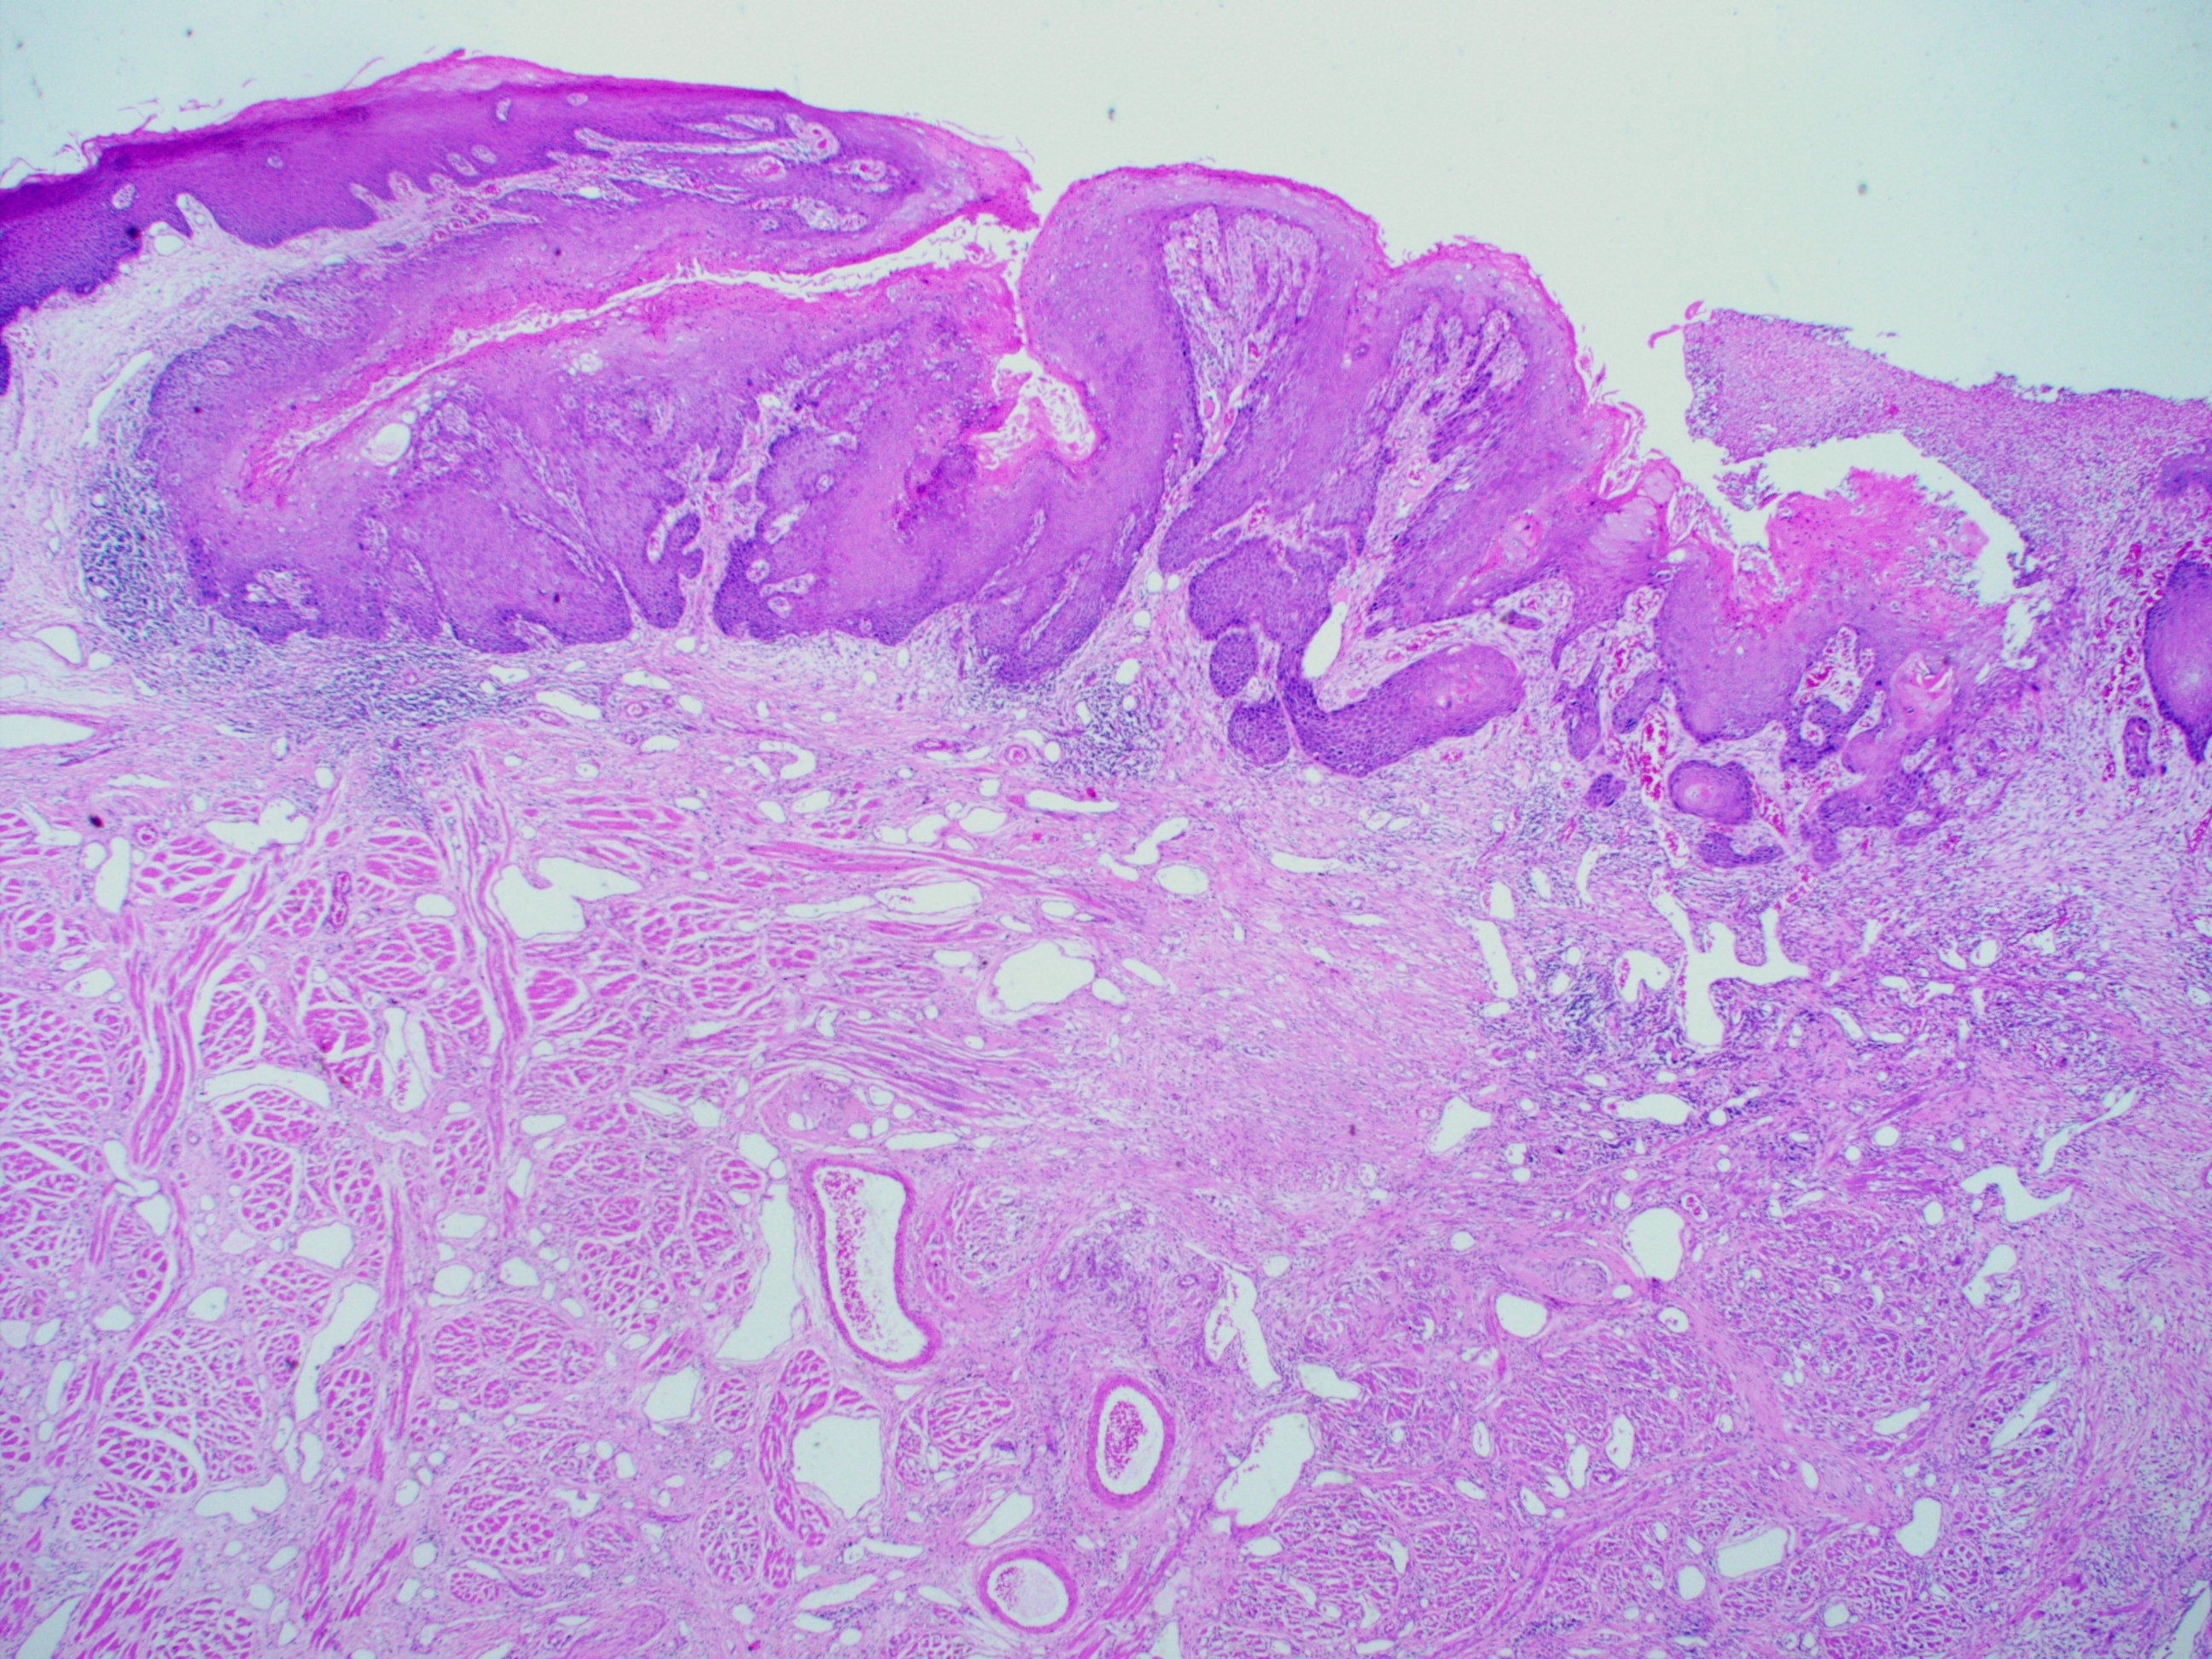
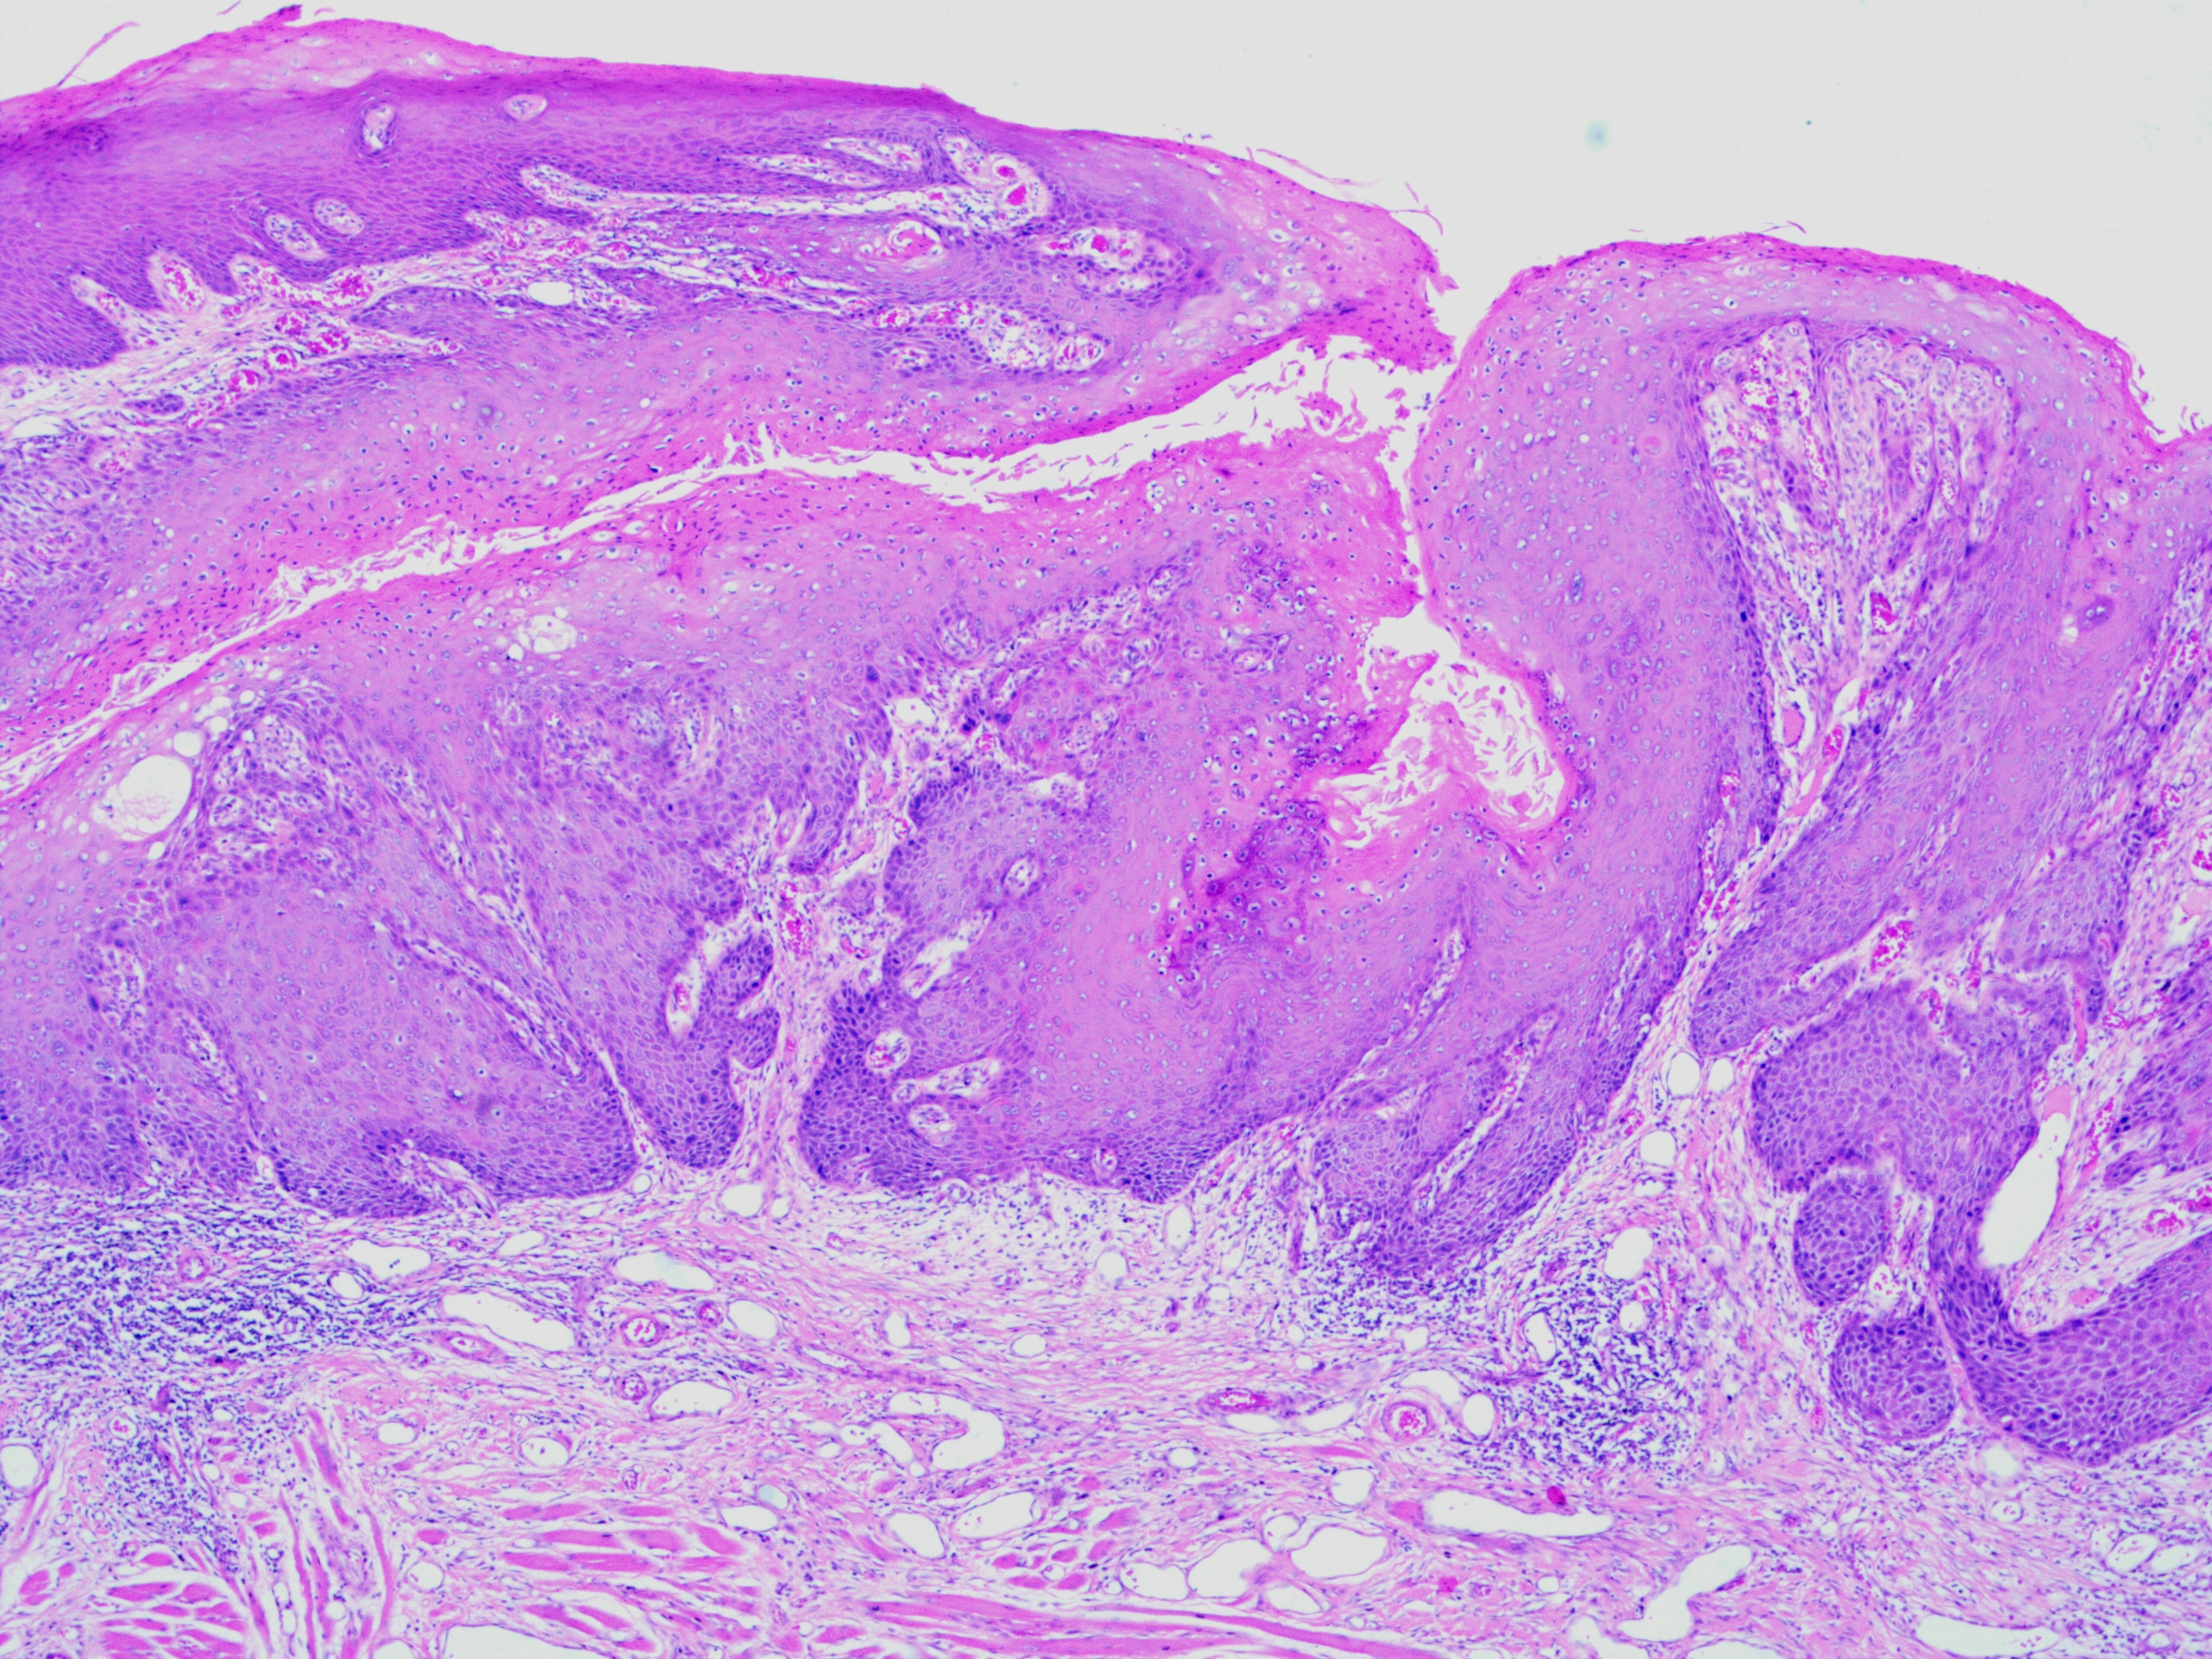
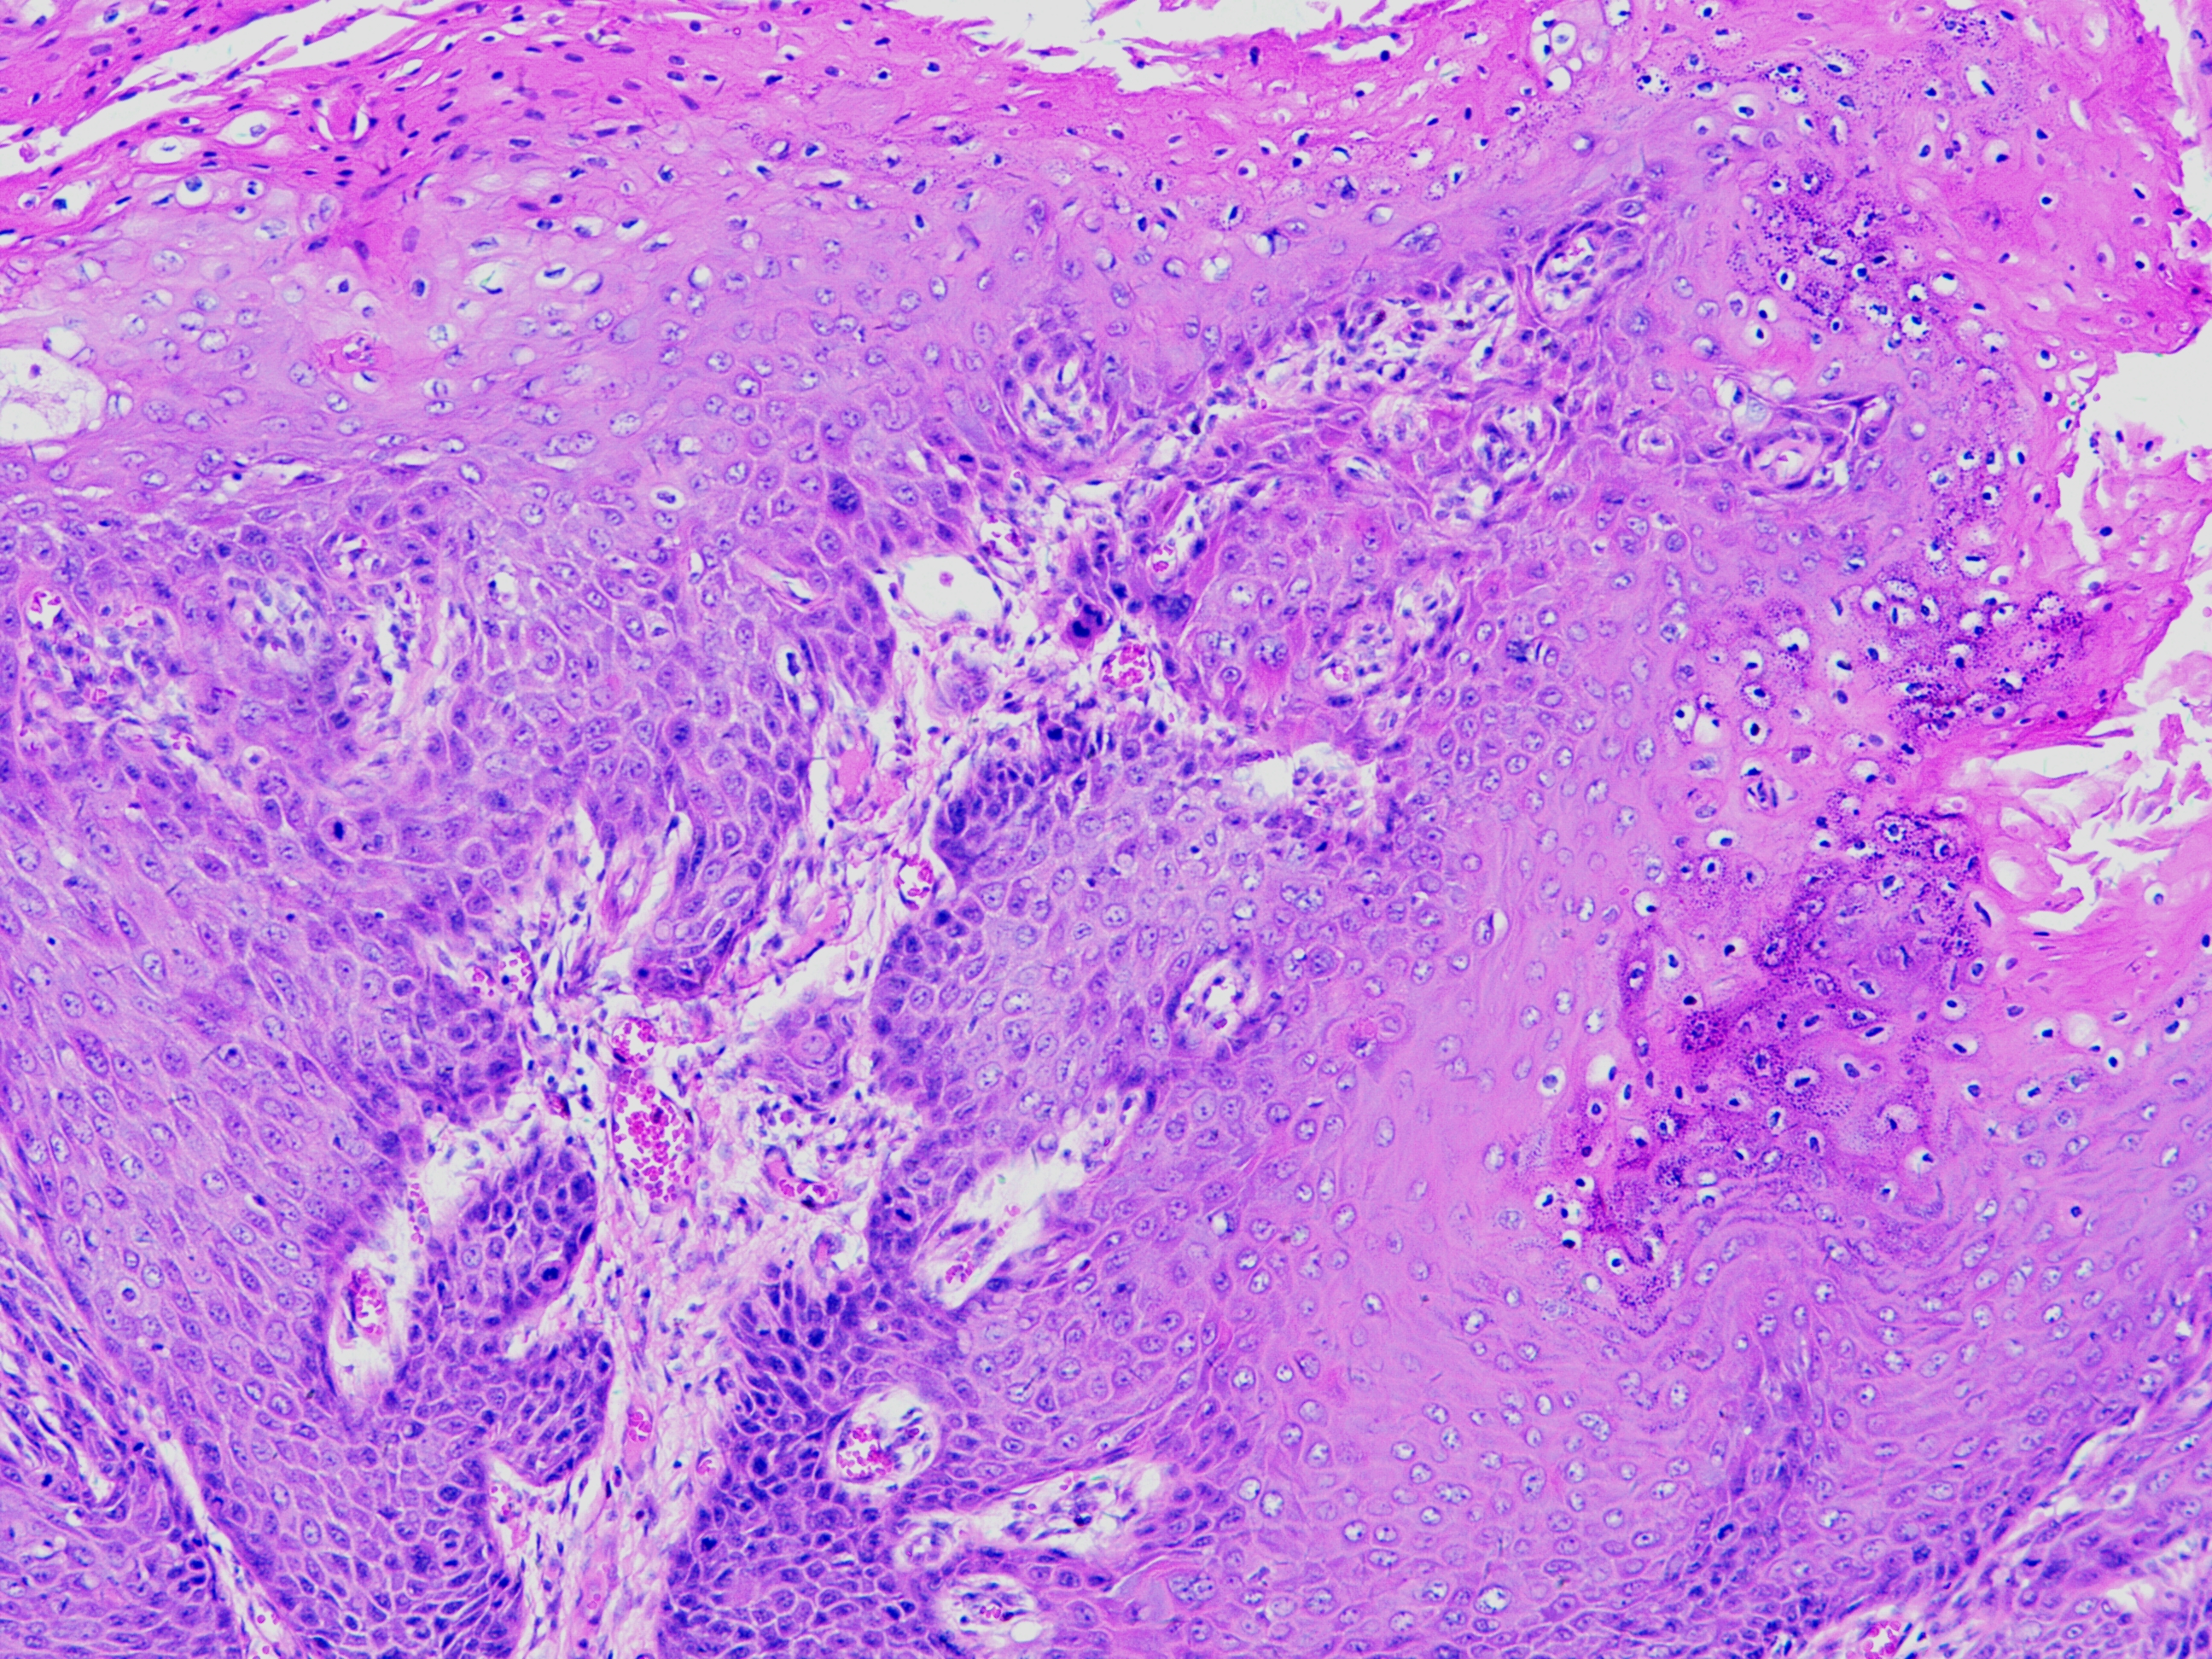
Light microscopy, hematoxylin and eosin stain, tissue from the tongue. In view is the tumor using 2x, 4x and 10x objectives, in that order.
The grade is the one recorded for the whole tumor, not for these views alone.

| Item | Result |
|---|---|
| Diagnosis | oral squamous cell carcinoma |
| Differentiation | well differentiated |